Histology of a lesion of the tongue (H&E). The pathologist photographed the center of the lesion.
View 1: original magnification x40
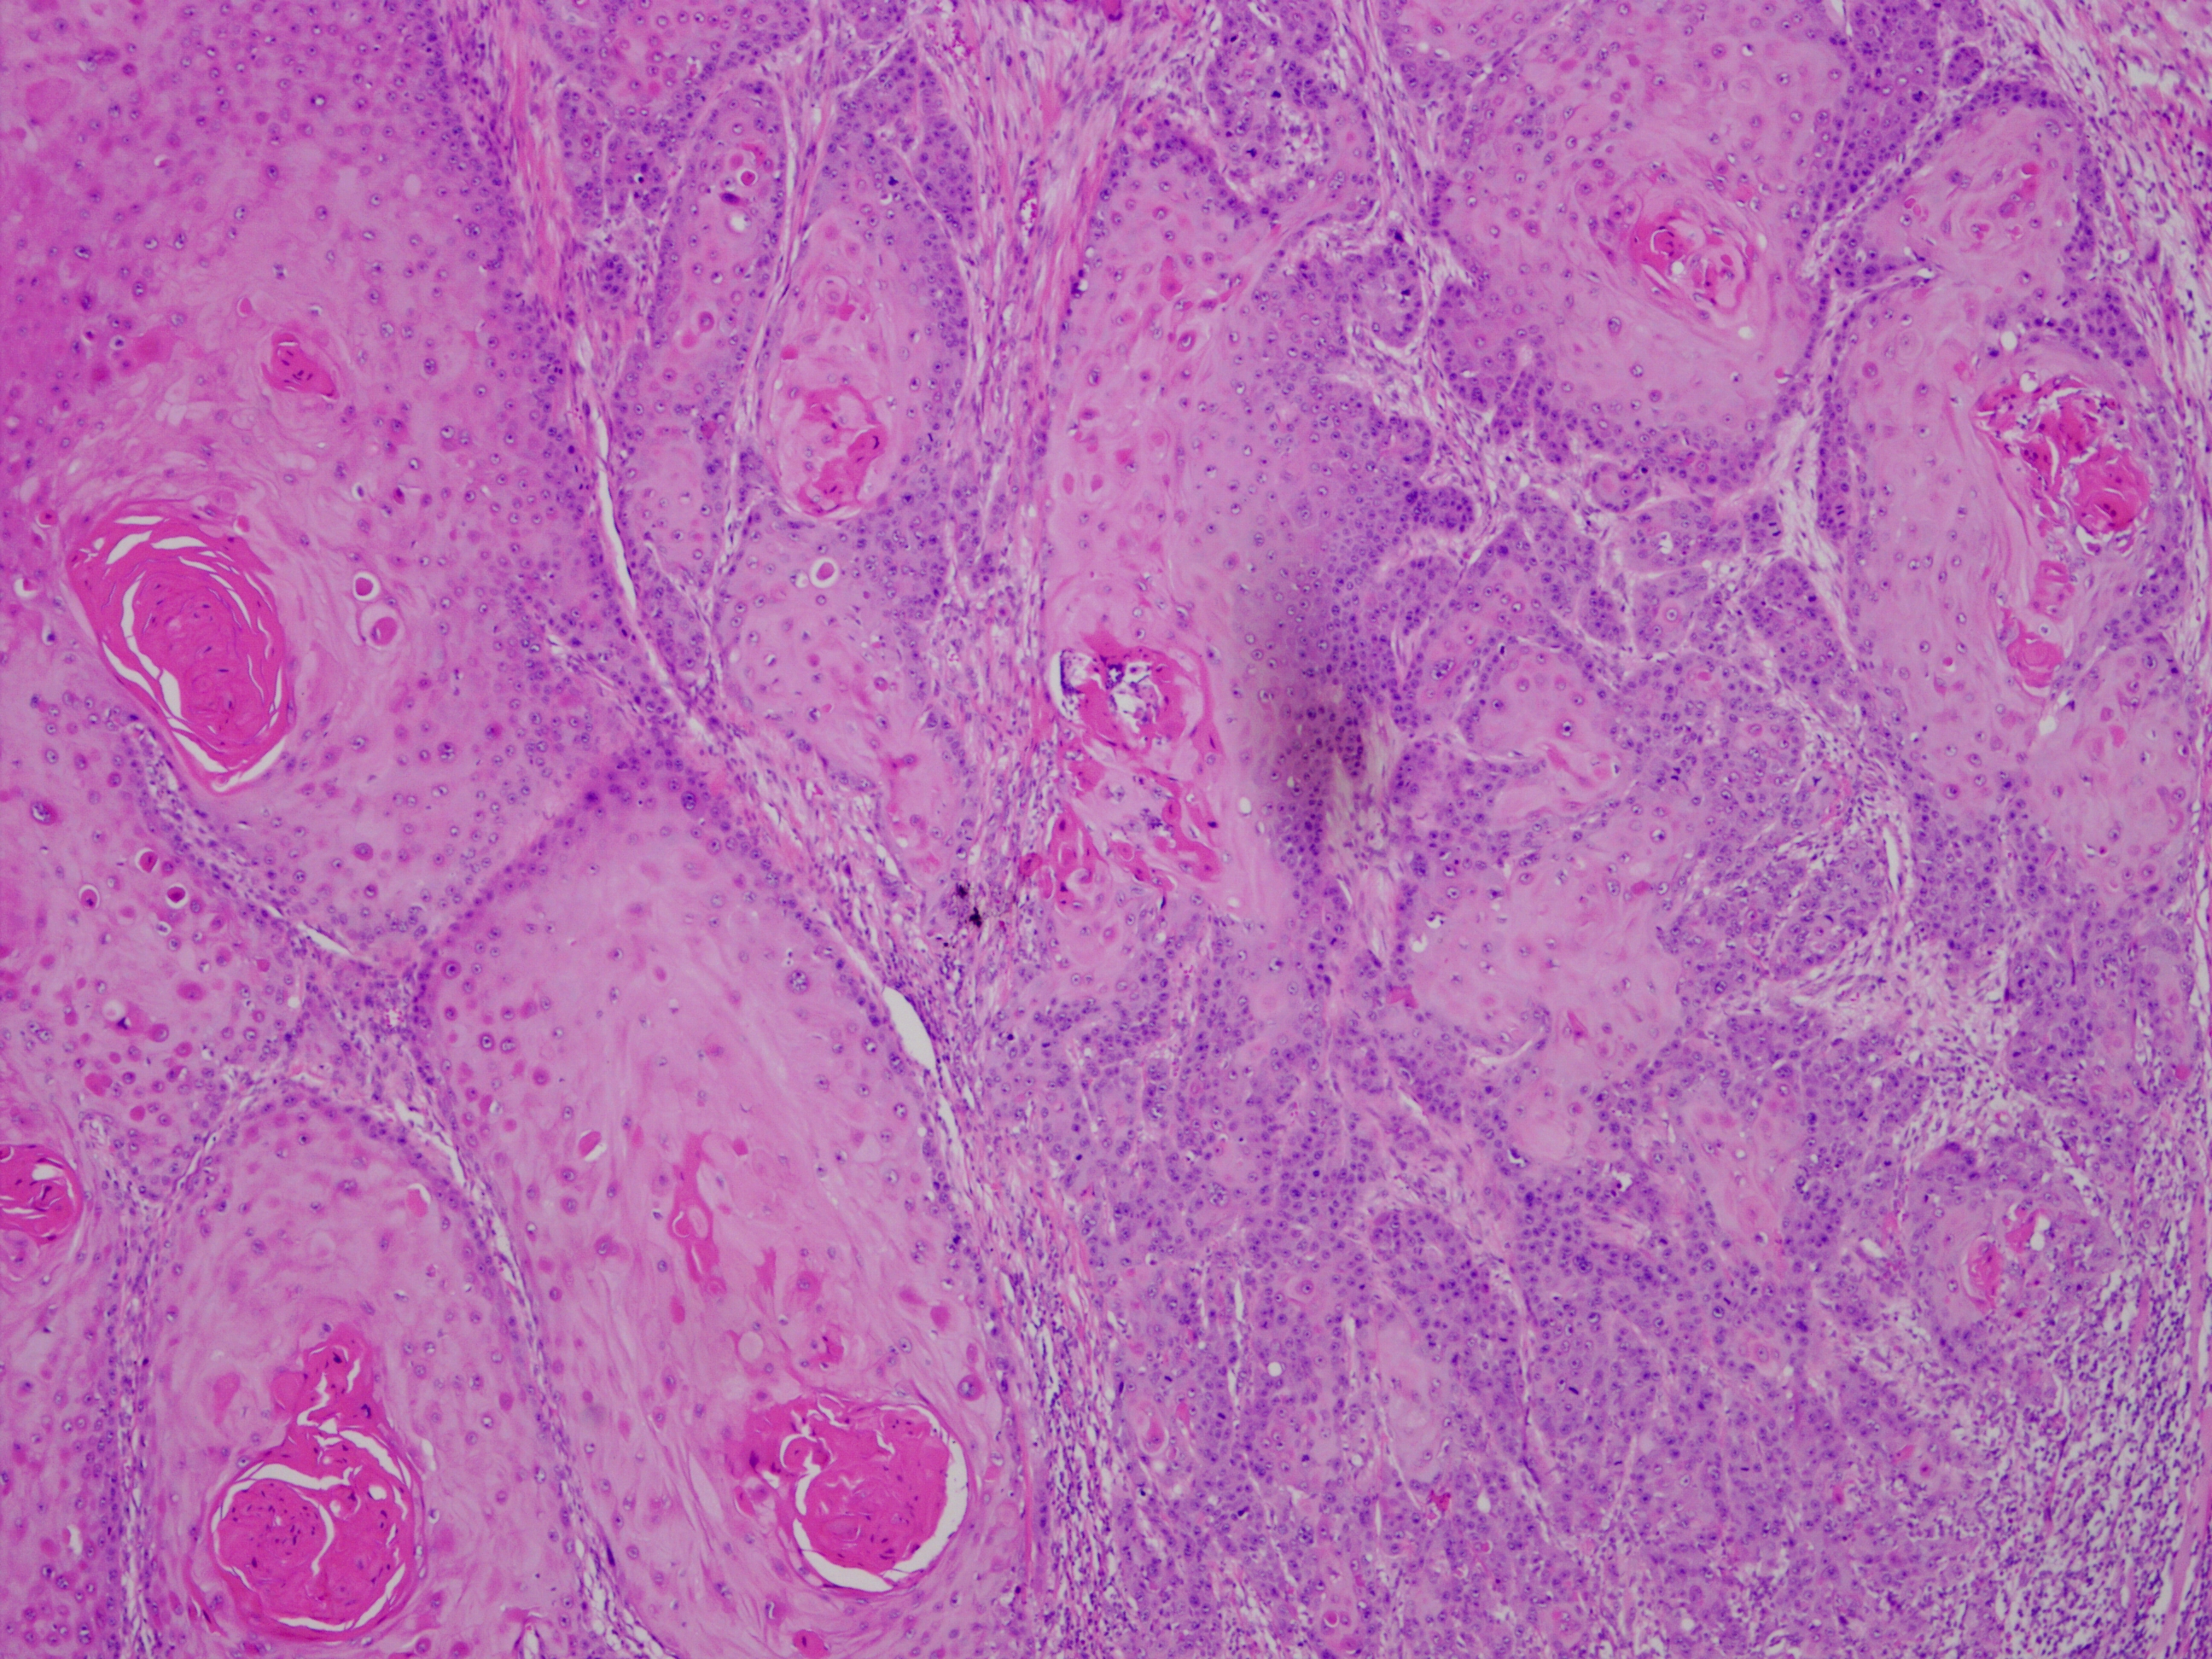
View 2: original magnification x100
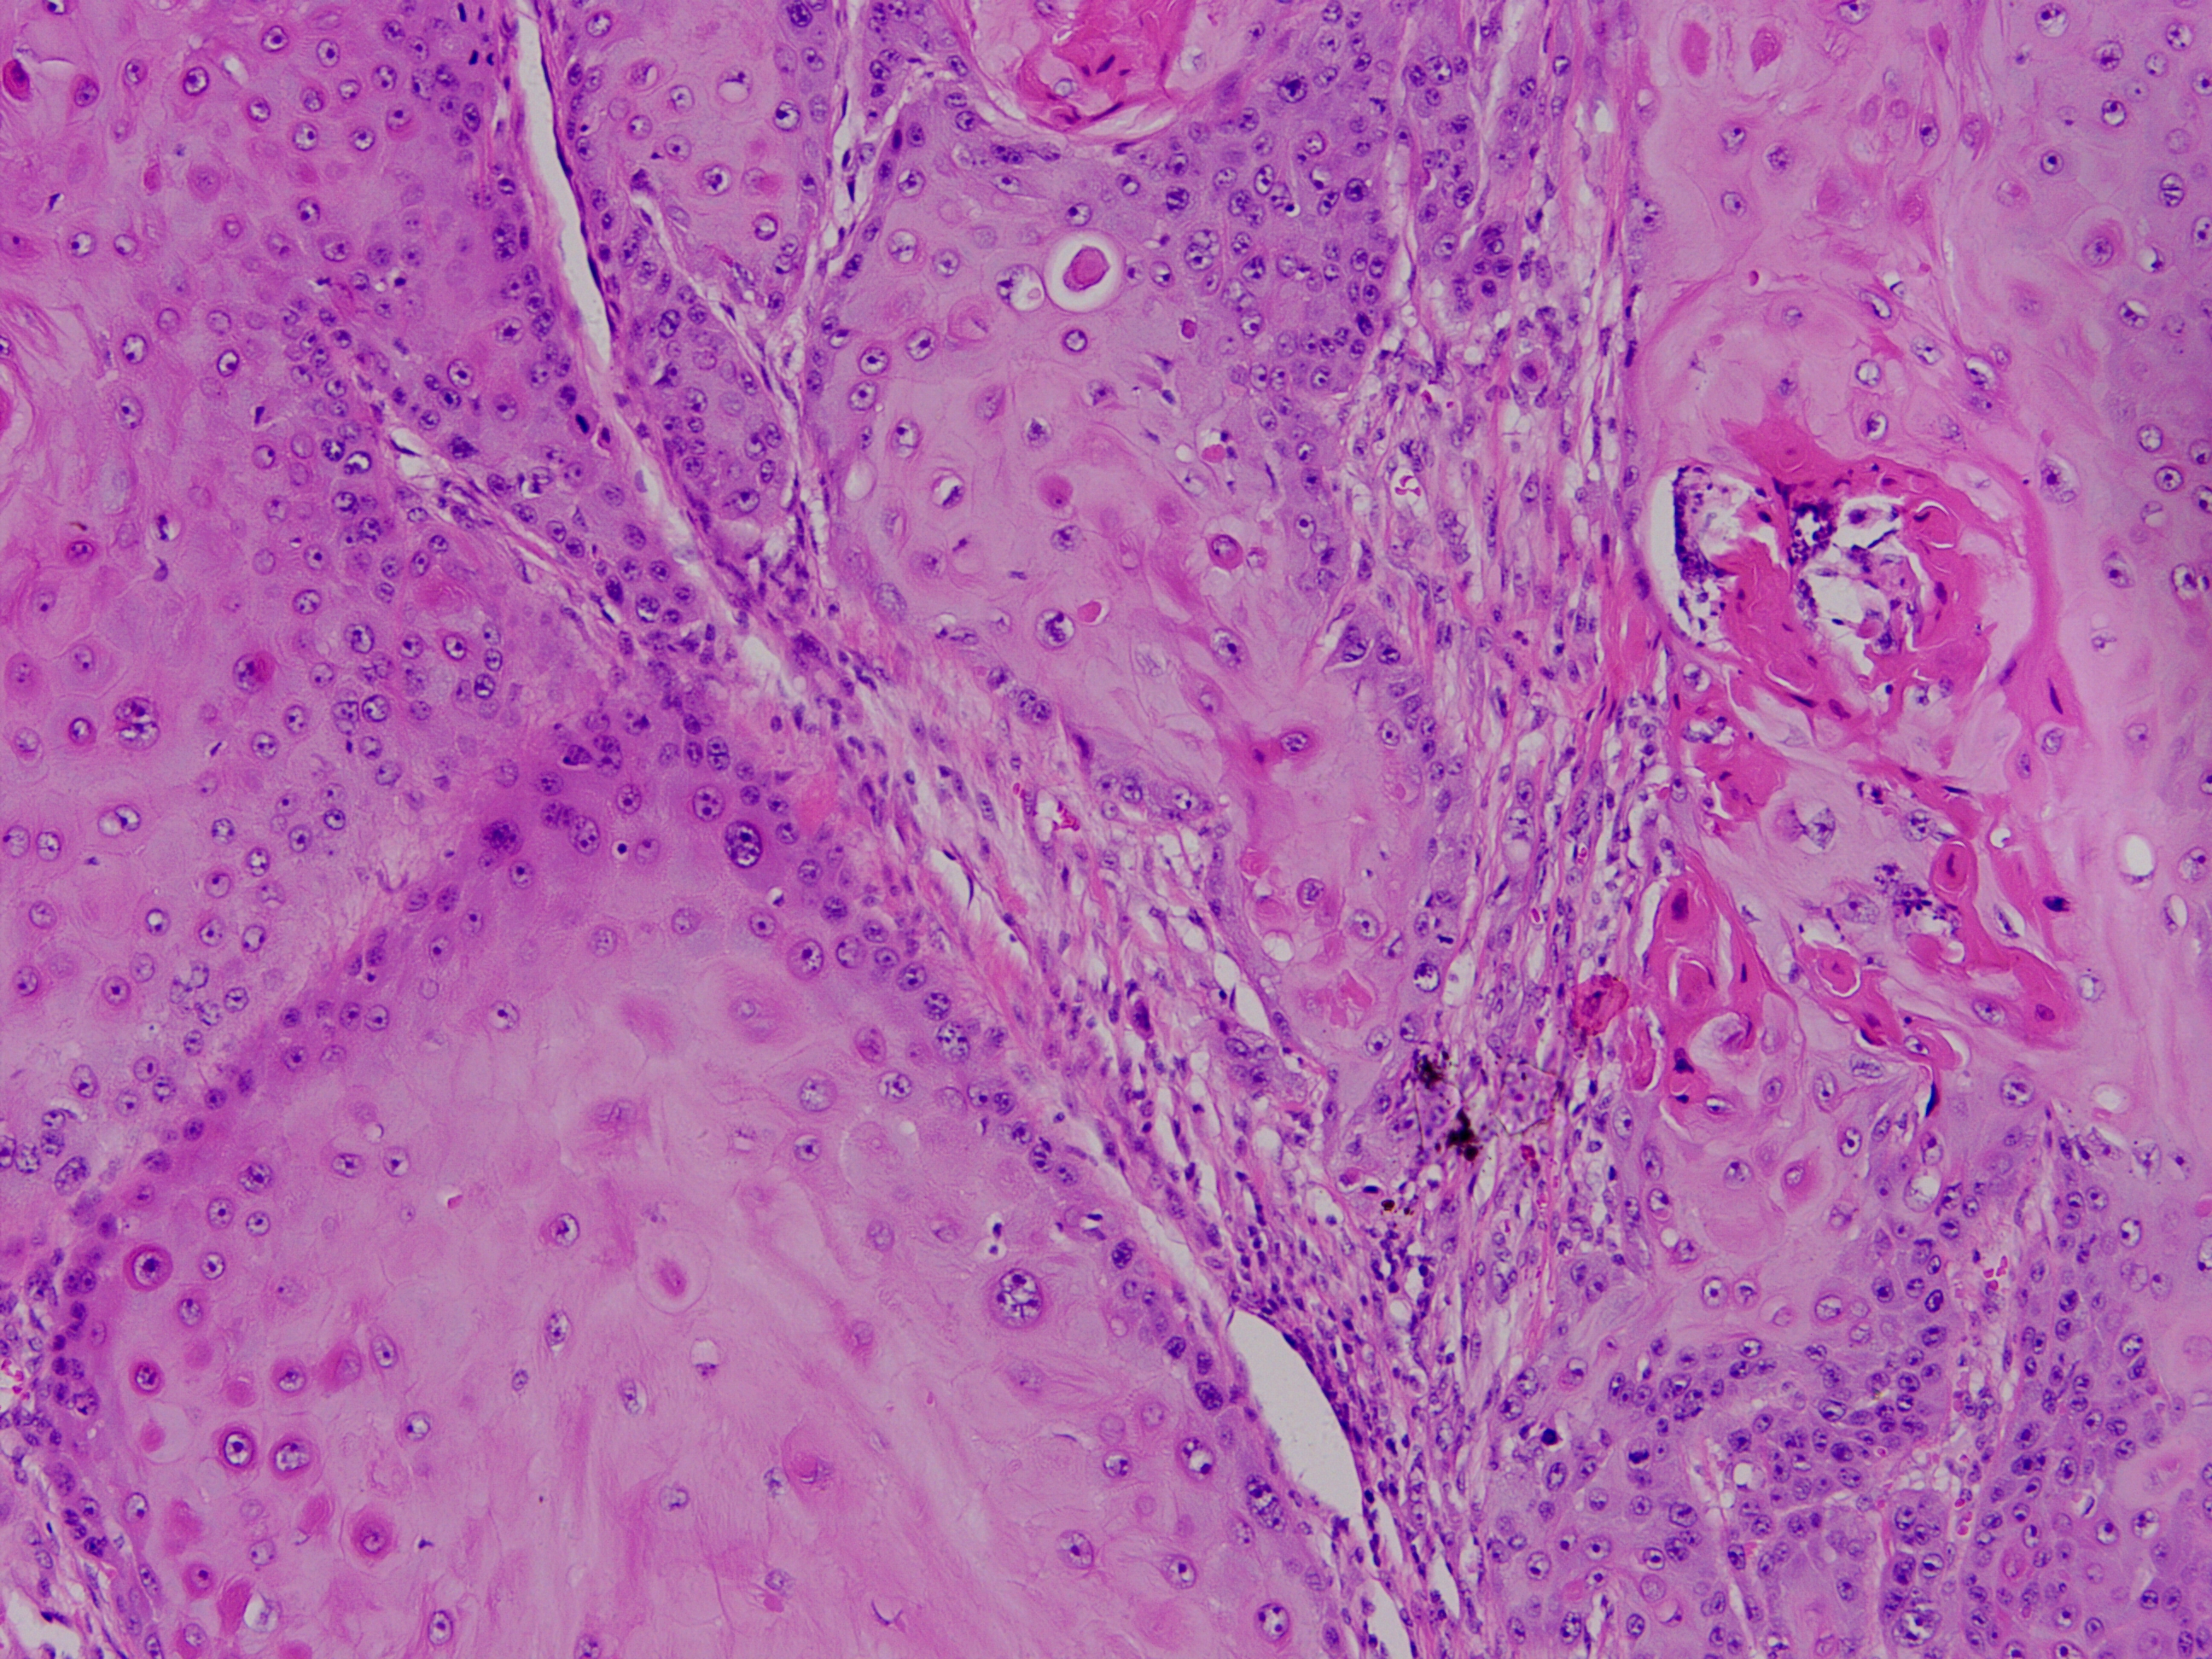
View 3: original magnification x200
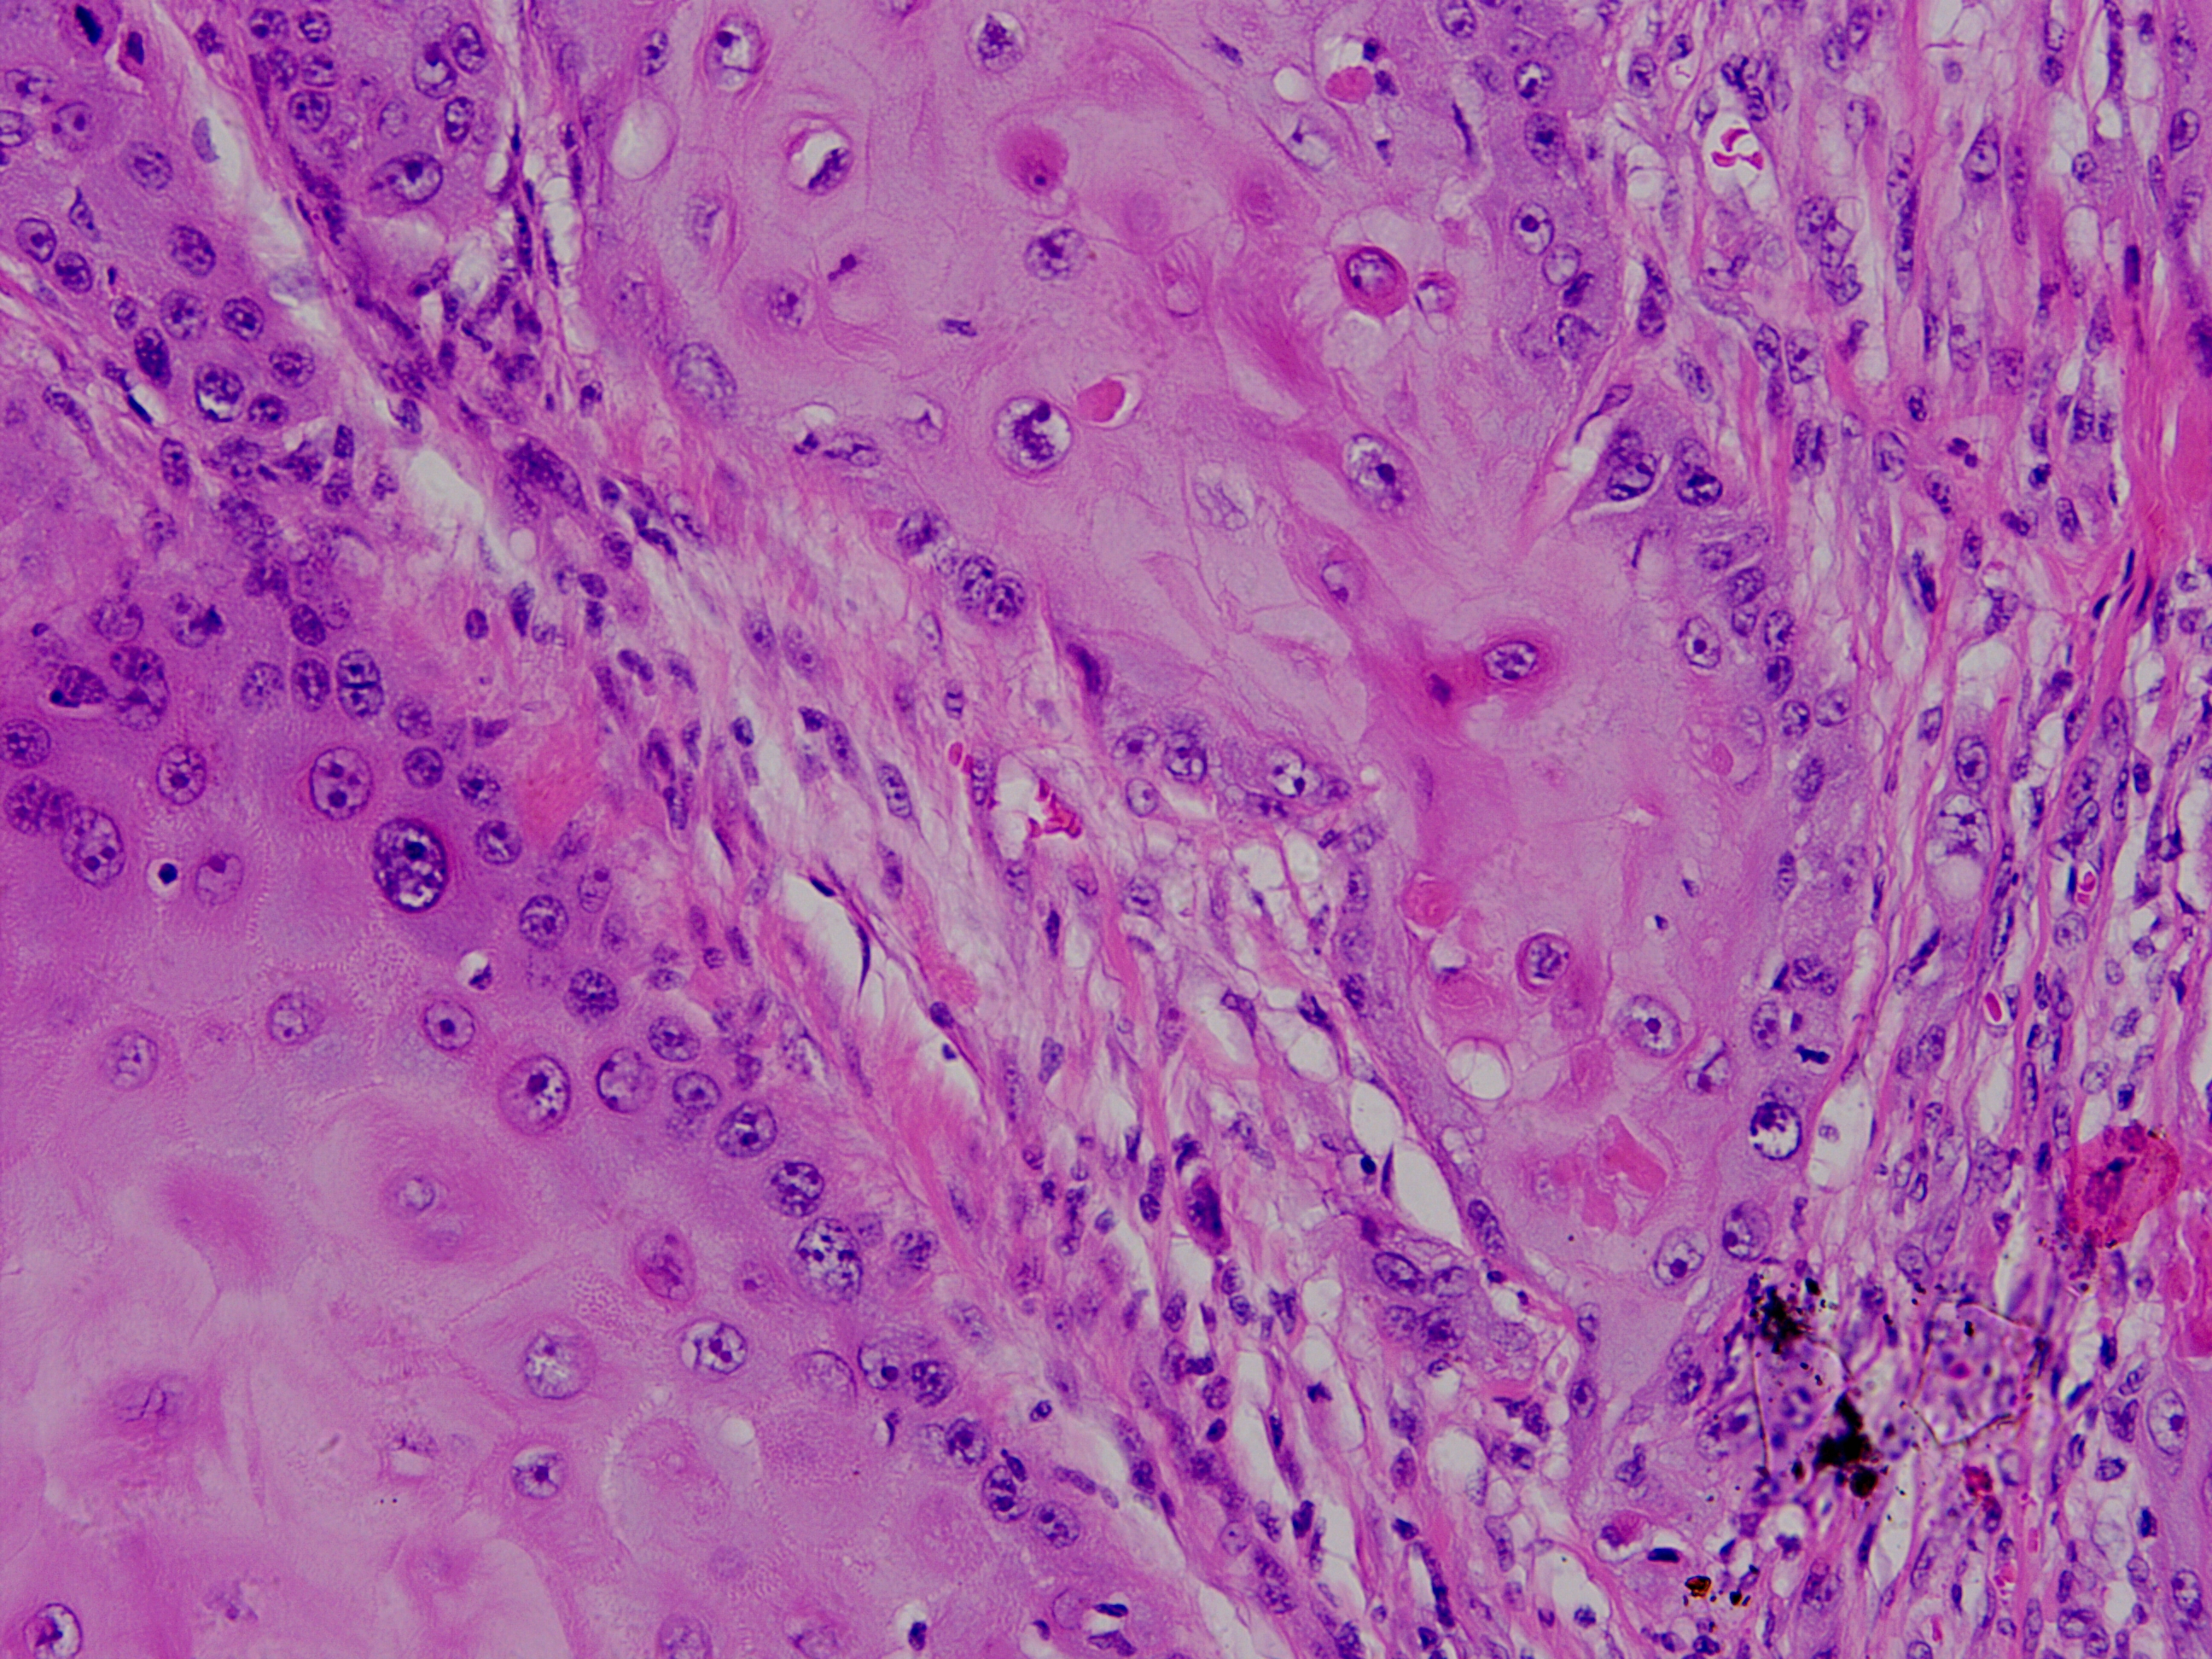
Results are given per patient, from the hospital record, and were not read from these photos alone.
Diagnosis: oral squamous cell carcinoma
Histologic grade: well differentiated
Vascular invasion: none recorded
Perineural invasion: none recorded
Regional lymph node metastasis: none recorded
Resection margin: negative